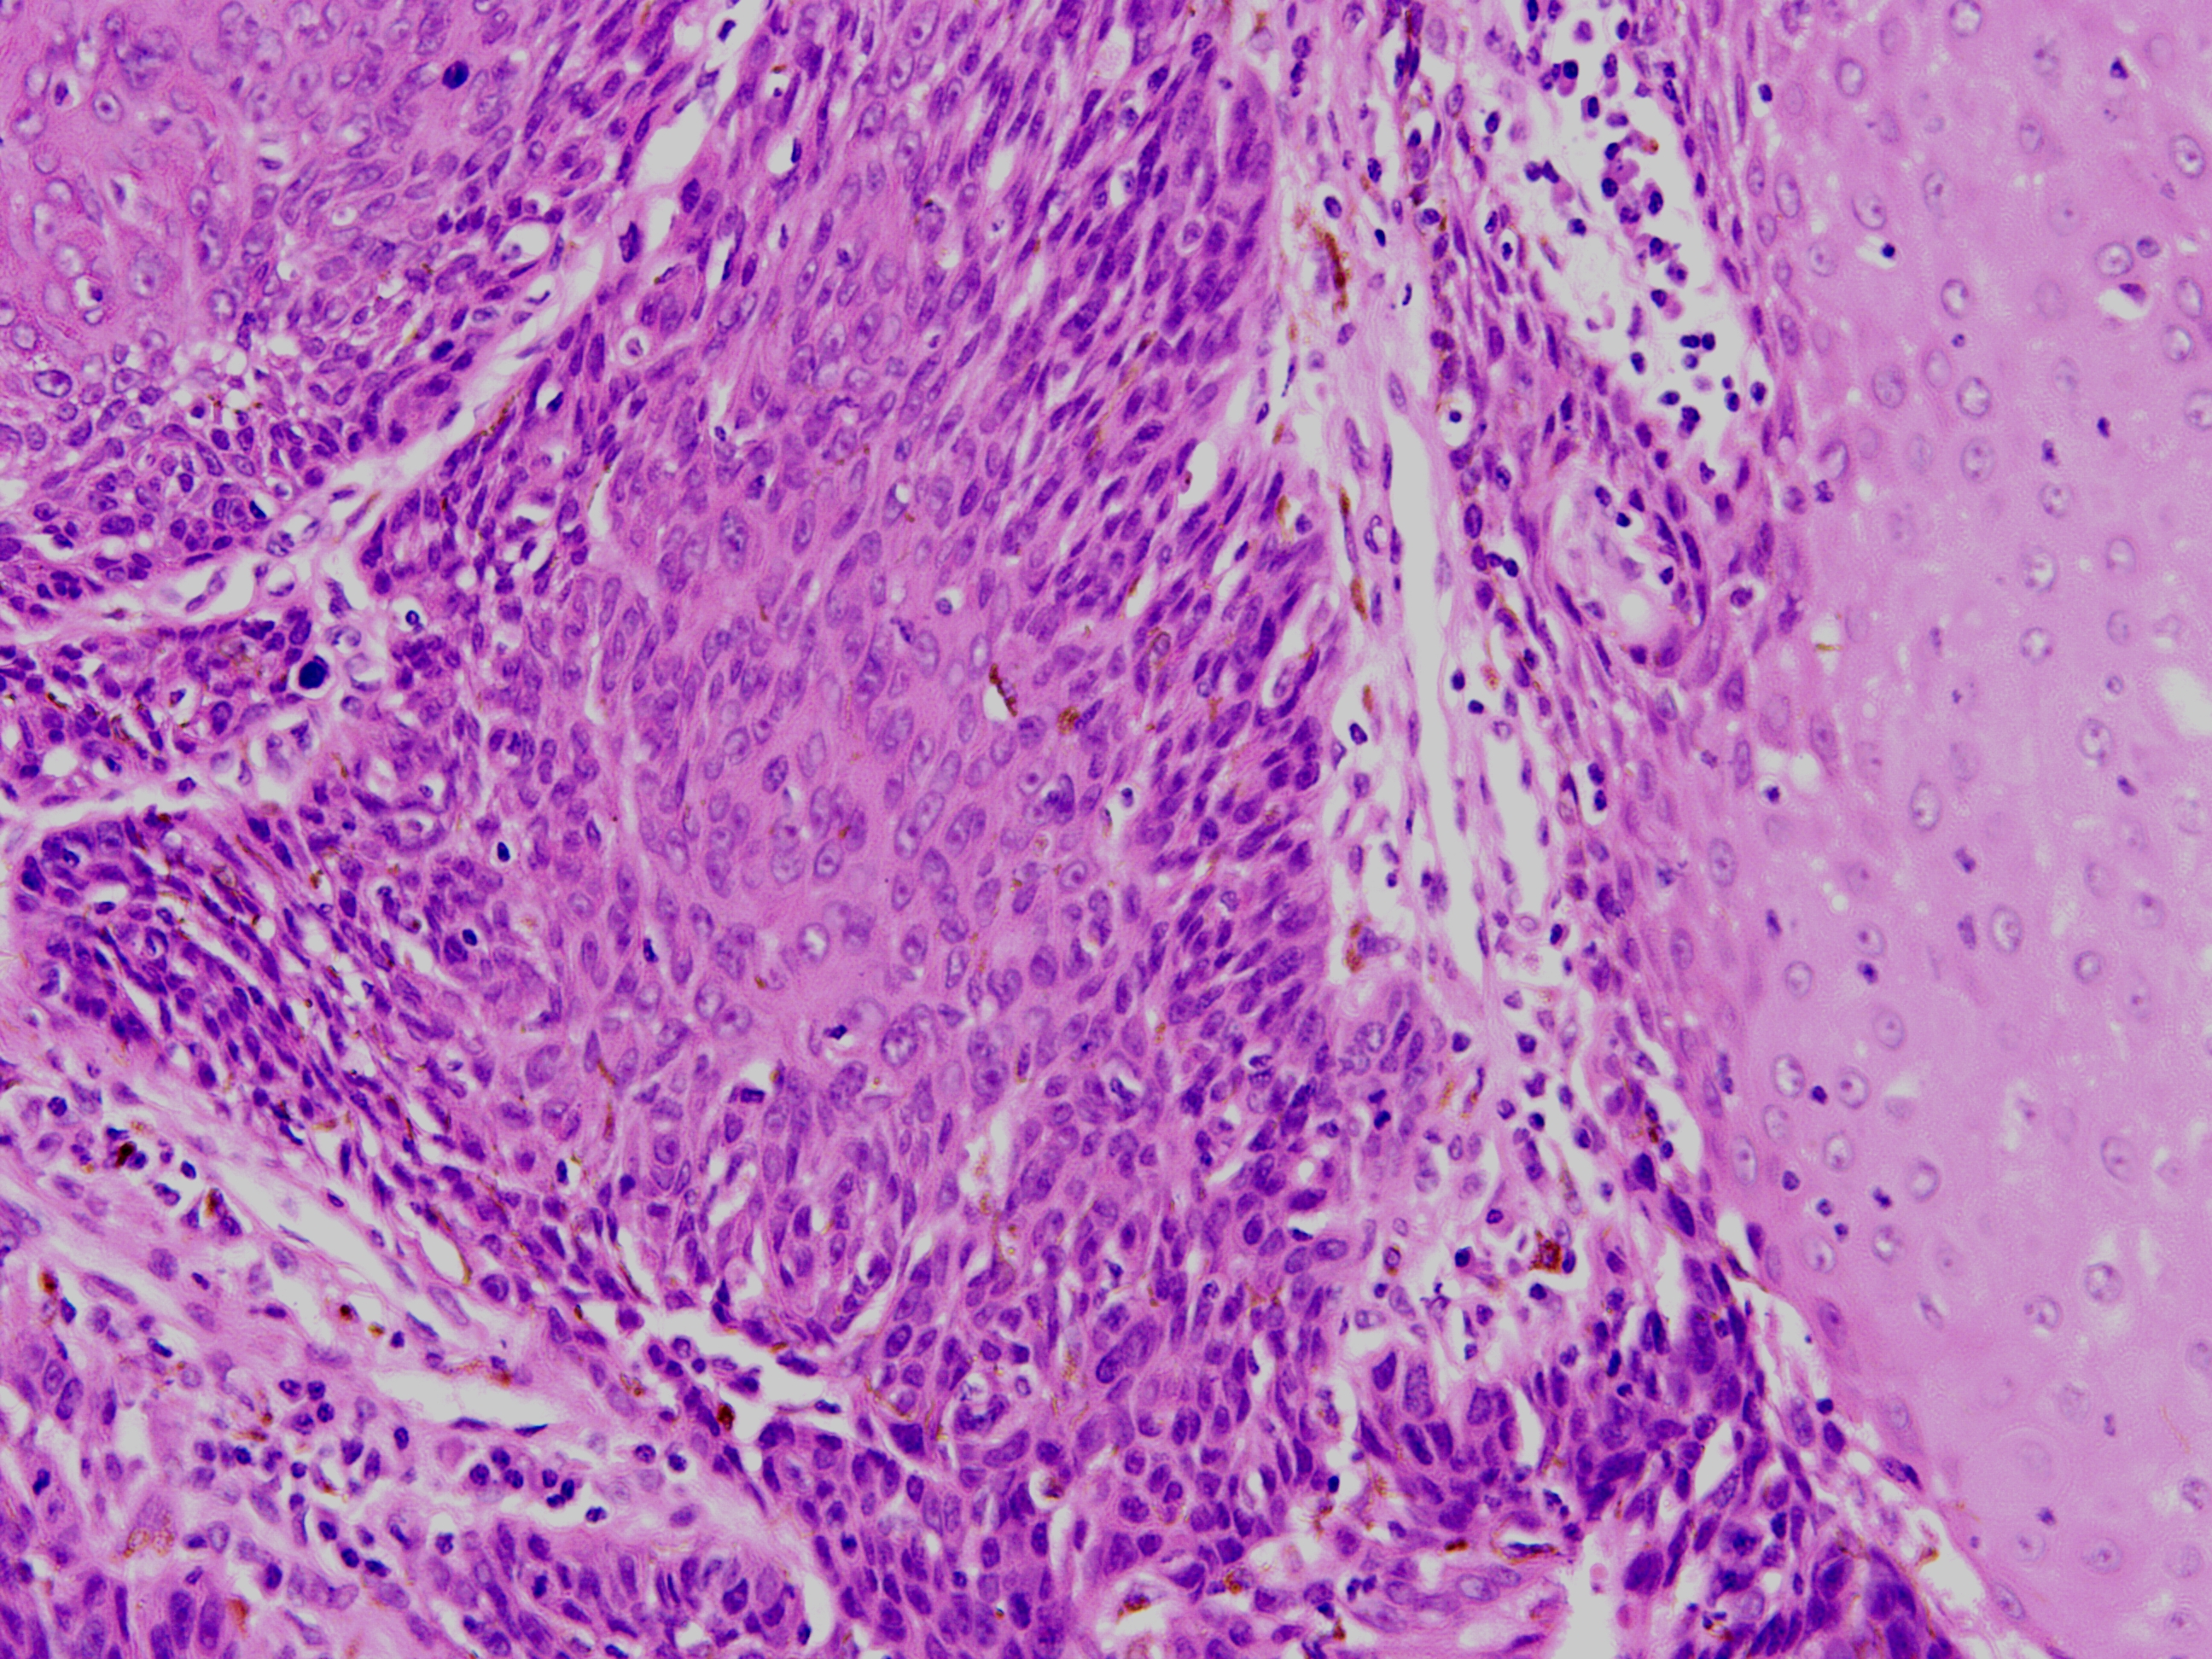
Above: 20× objective.
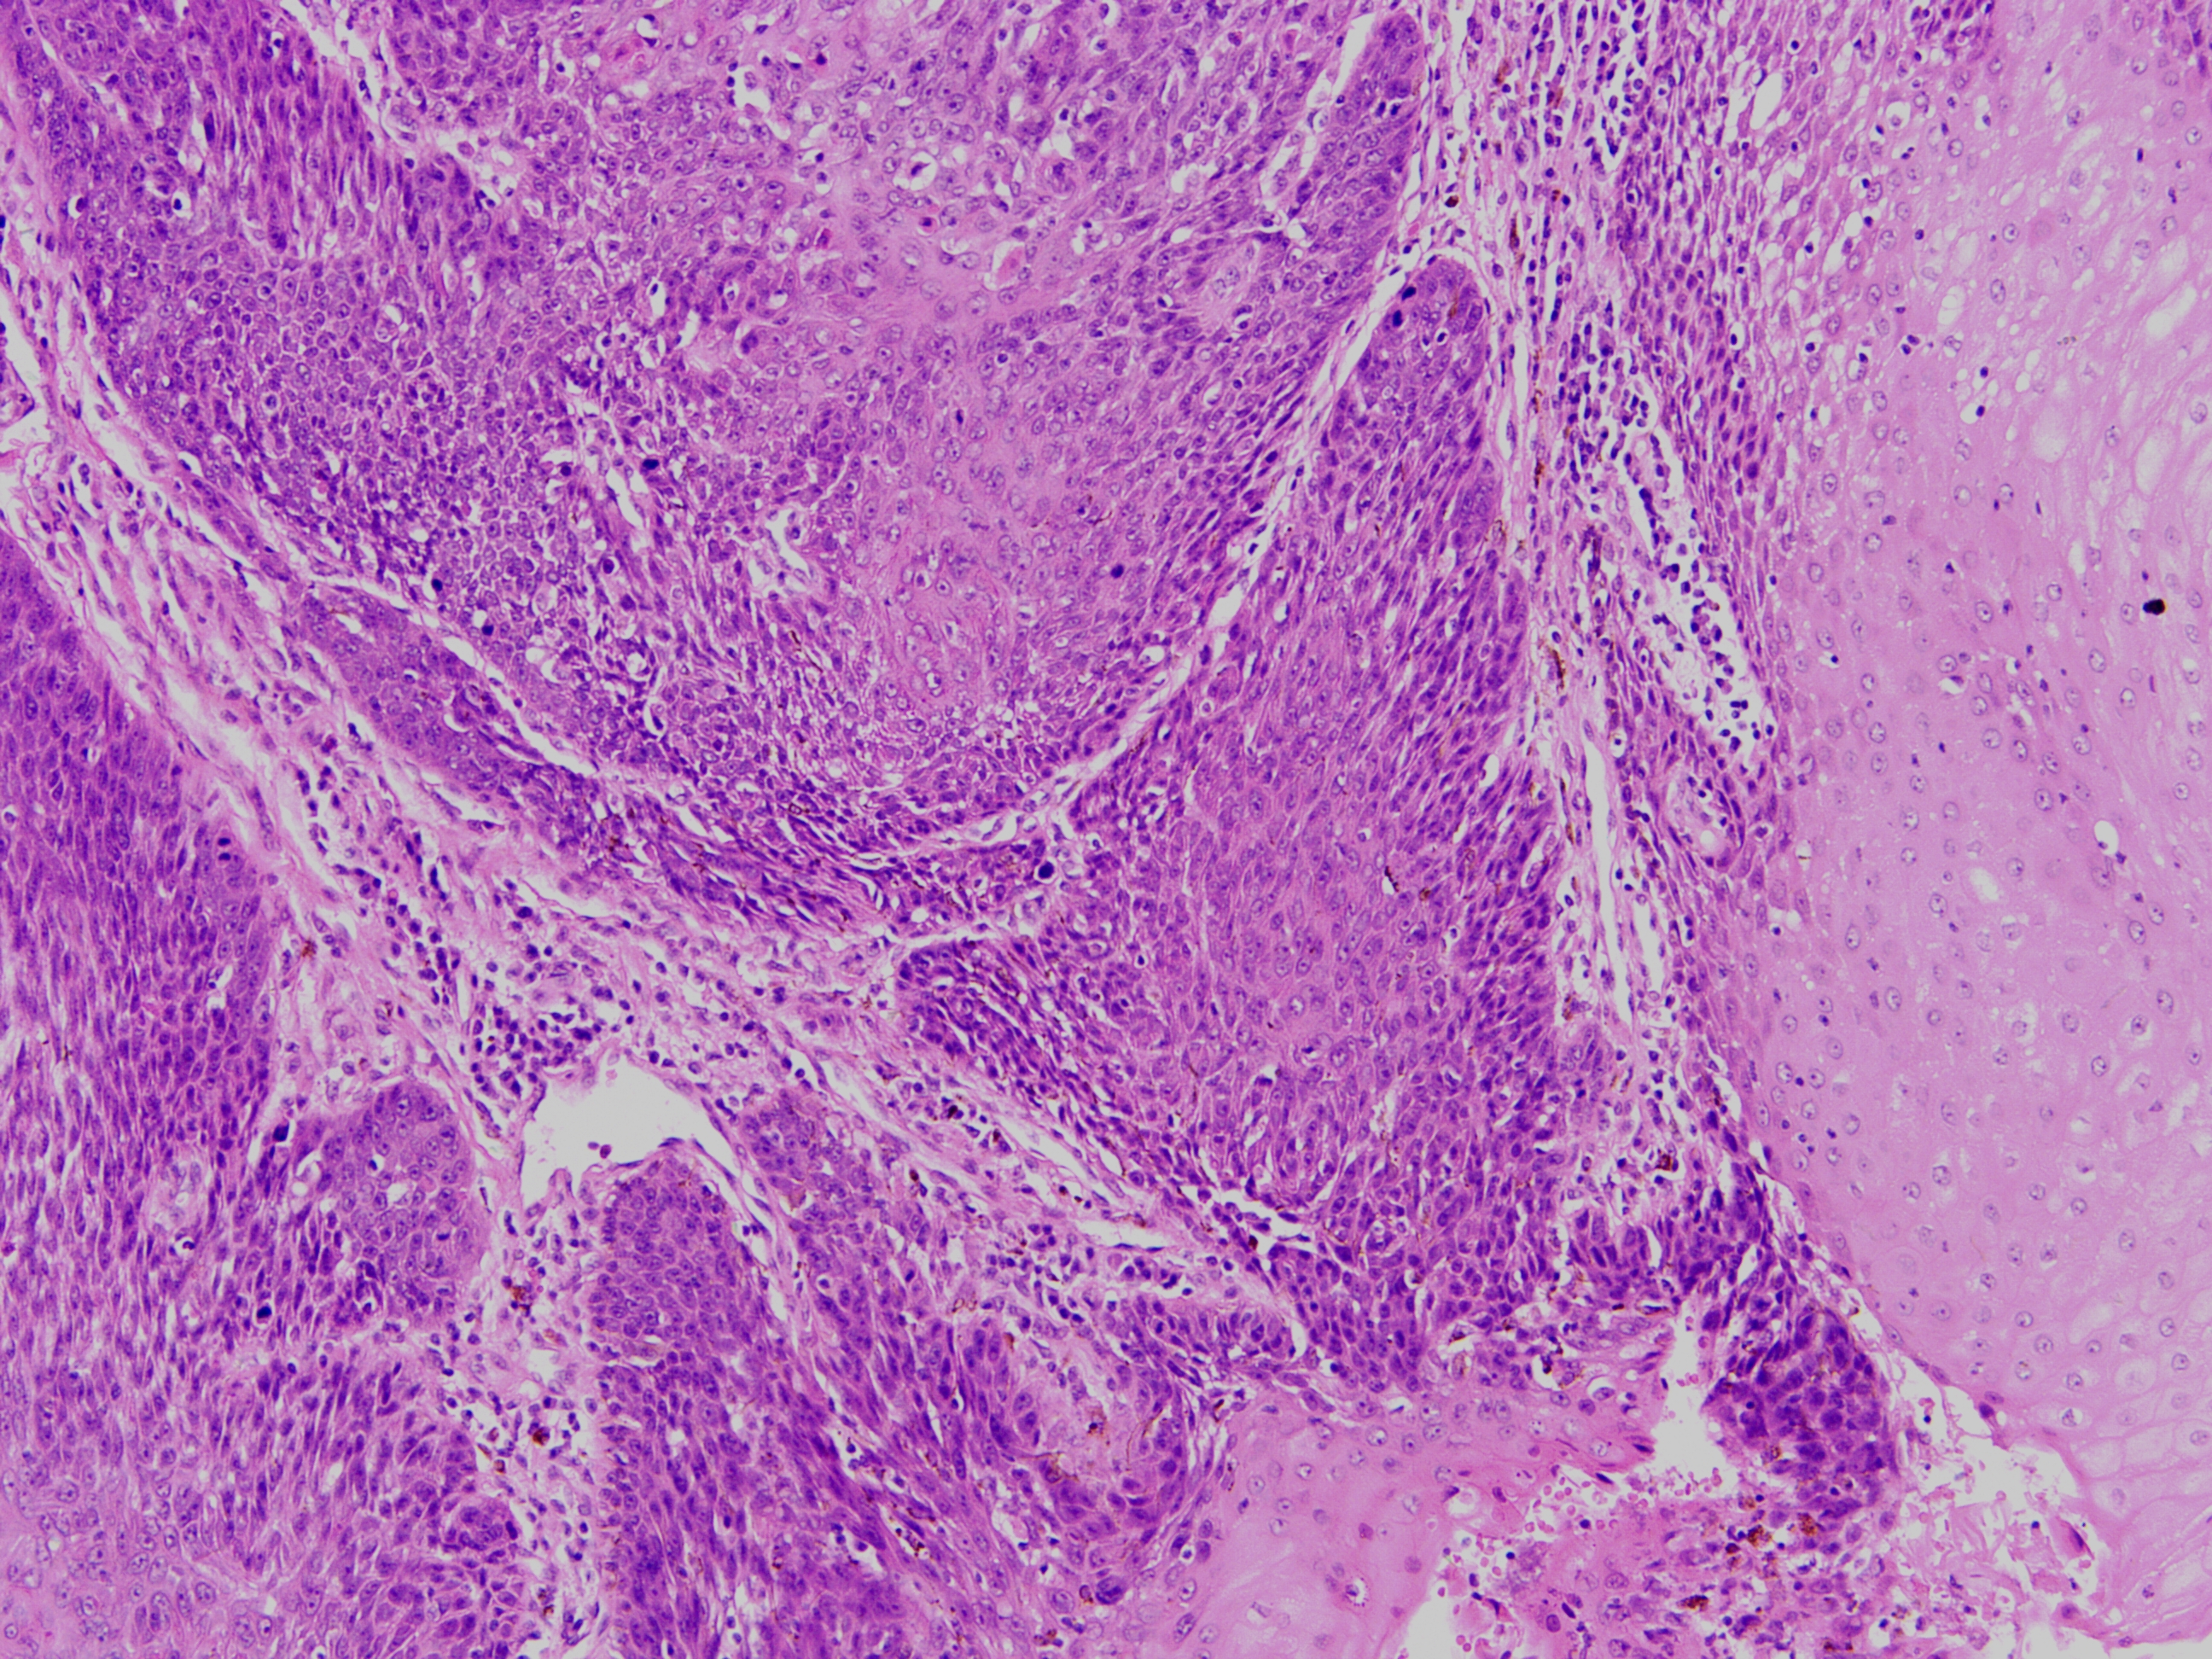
Above: 10× objective.
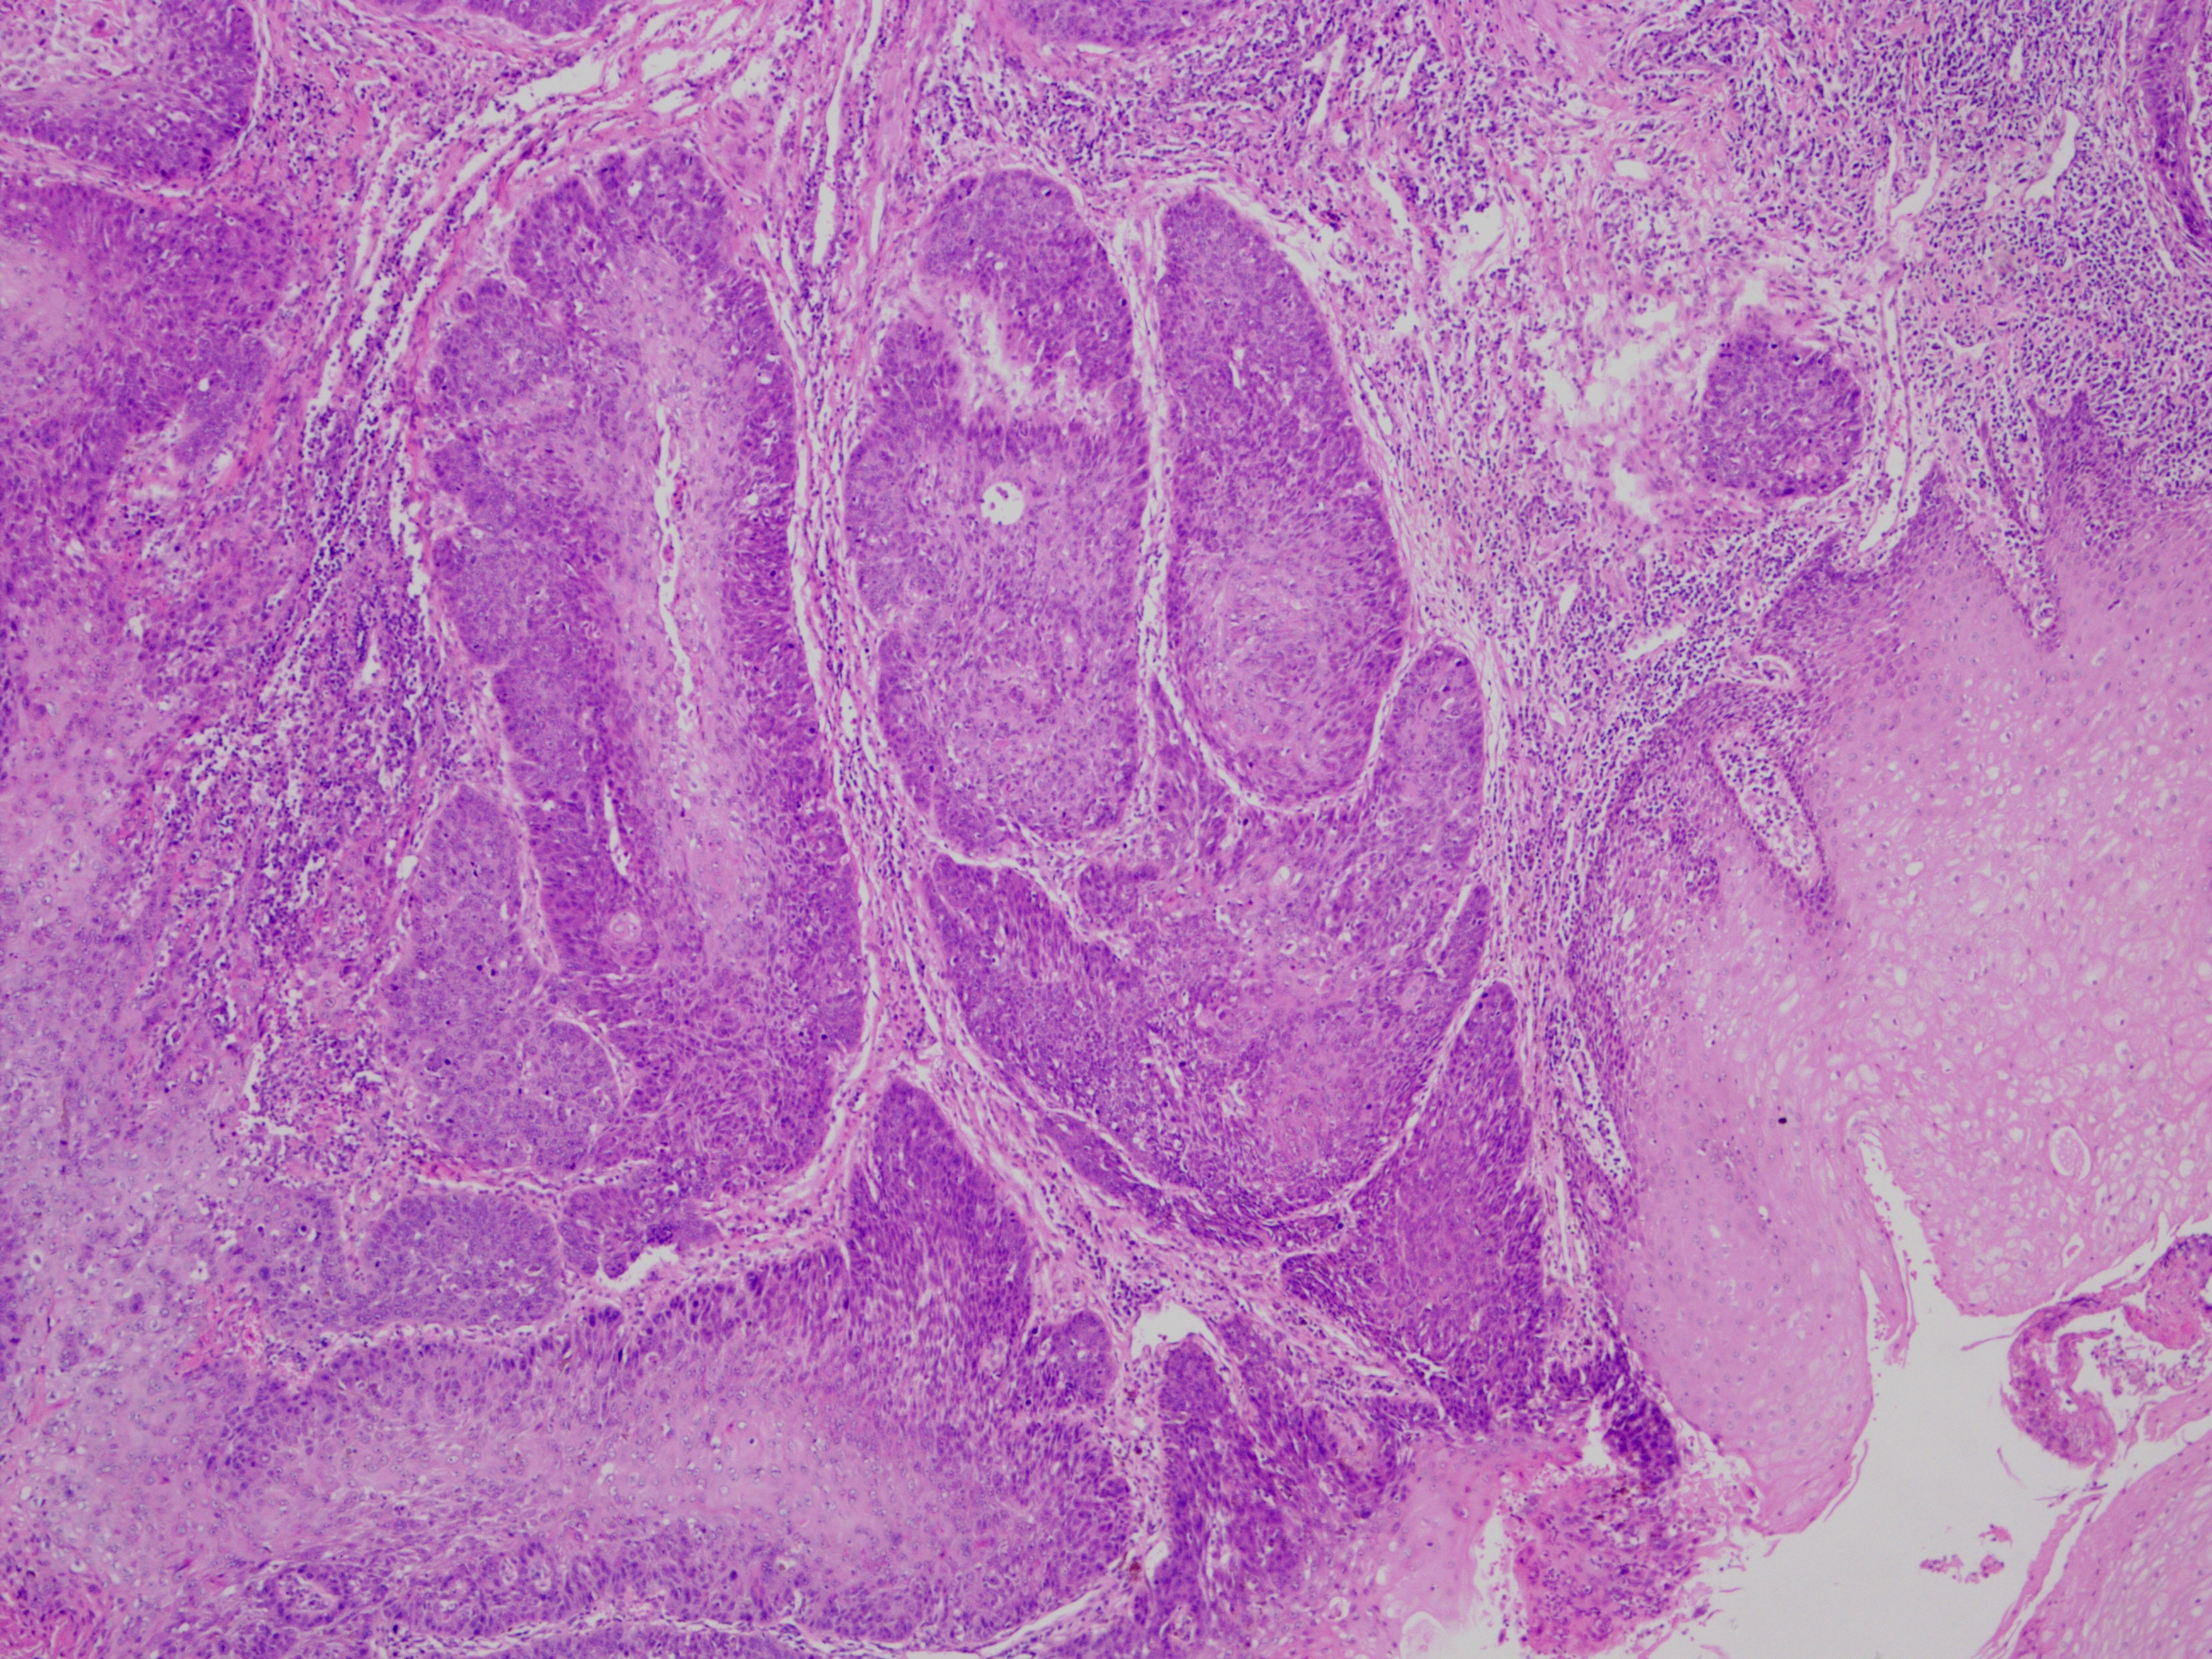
Above: 4× objective.
Formalin-fixed, paraffin-embedded tissue from the gingiva or jaw, stained with H&E; three microscope photos from the tumor.
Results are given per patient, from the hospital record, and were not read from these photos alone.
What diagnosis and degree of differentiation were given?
Well differentiated oral squamous cell carcinoma.
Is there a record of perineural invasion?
No, none was recorded.
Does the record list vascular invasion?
No, none was recorded.
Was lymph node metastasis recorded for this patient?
No, none was recorded.
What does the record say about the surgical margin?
Clear of tumor.